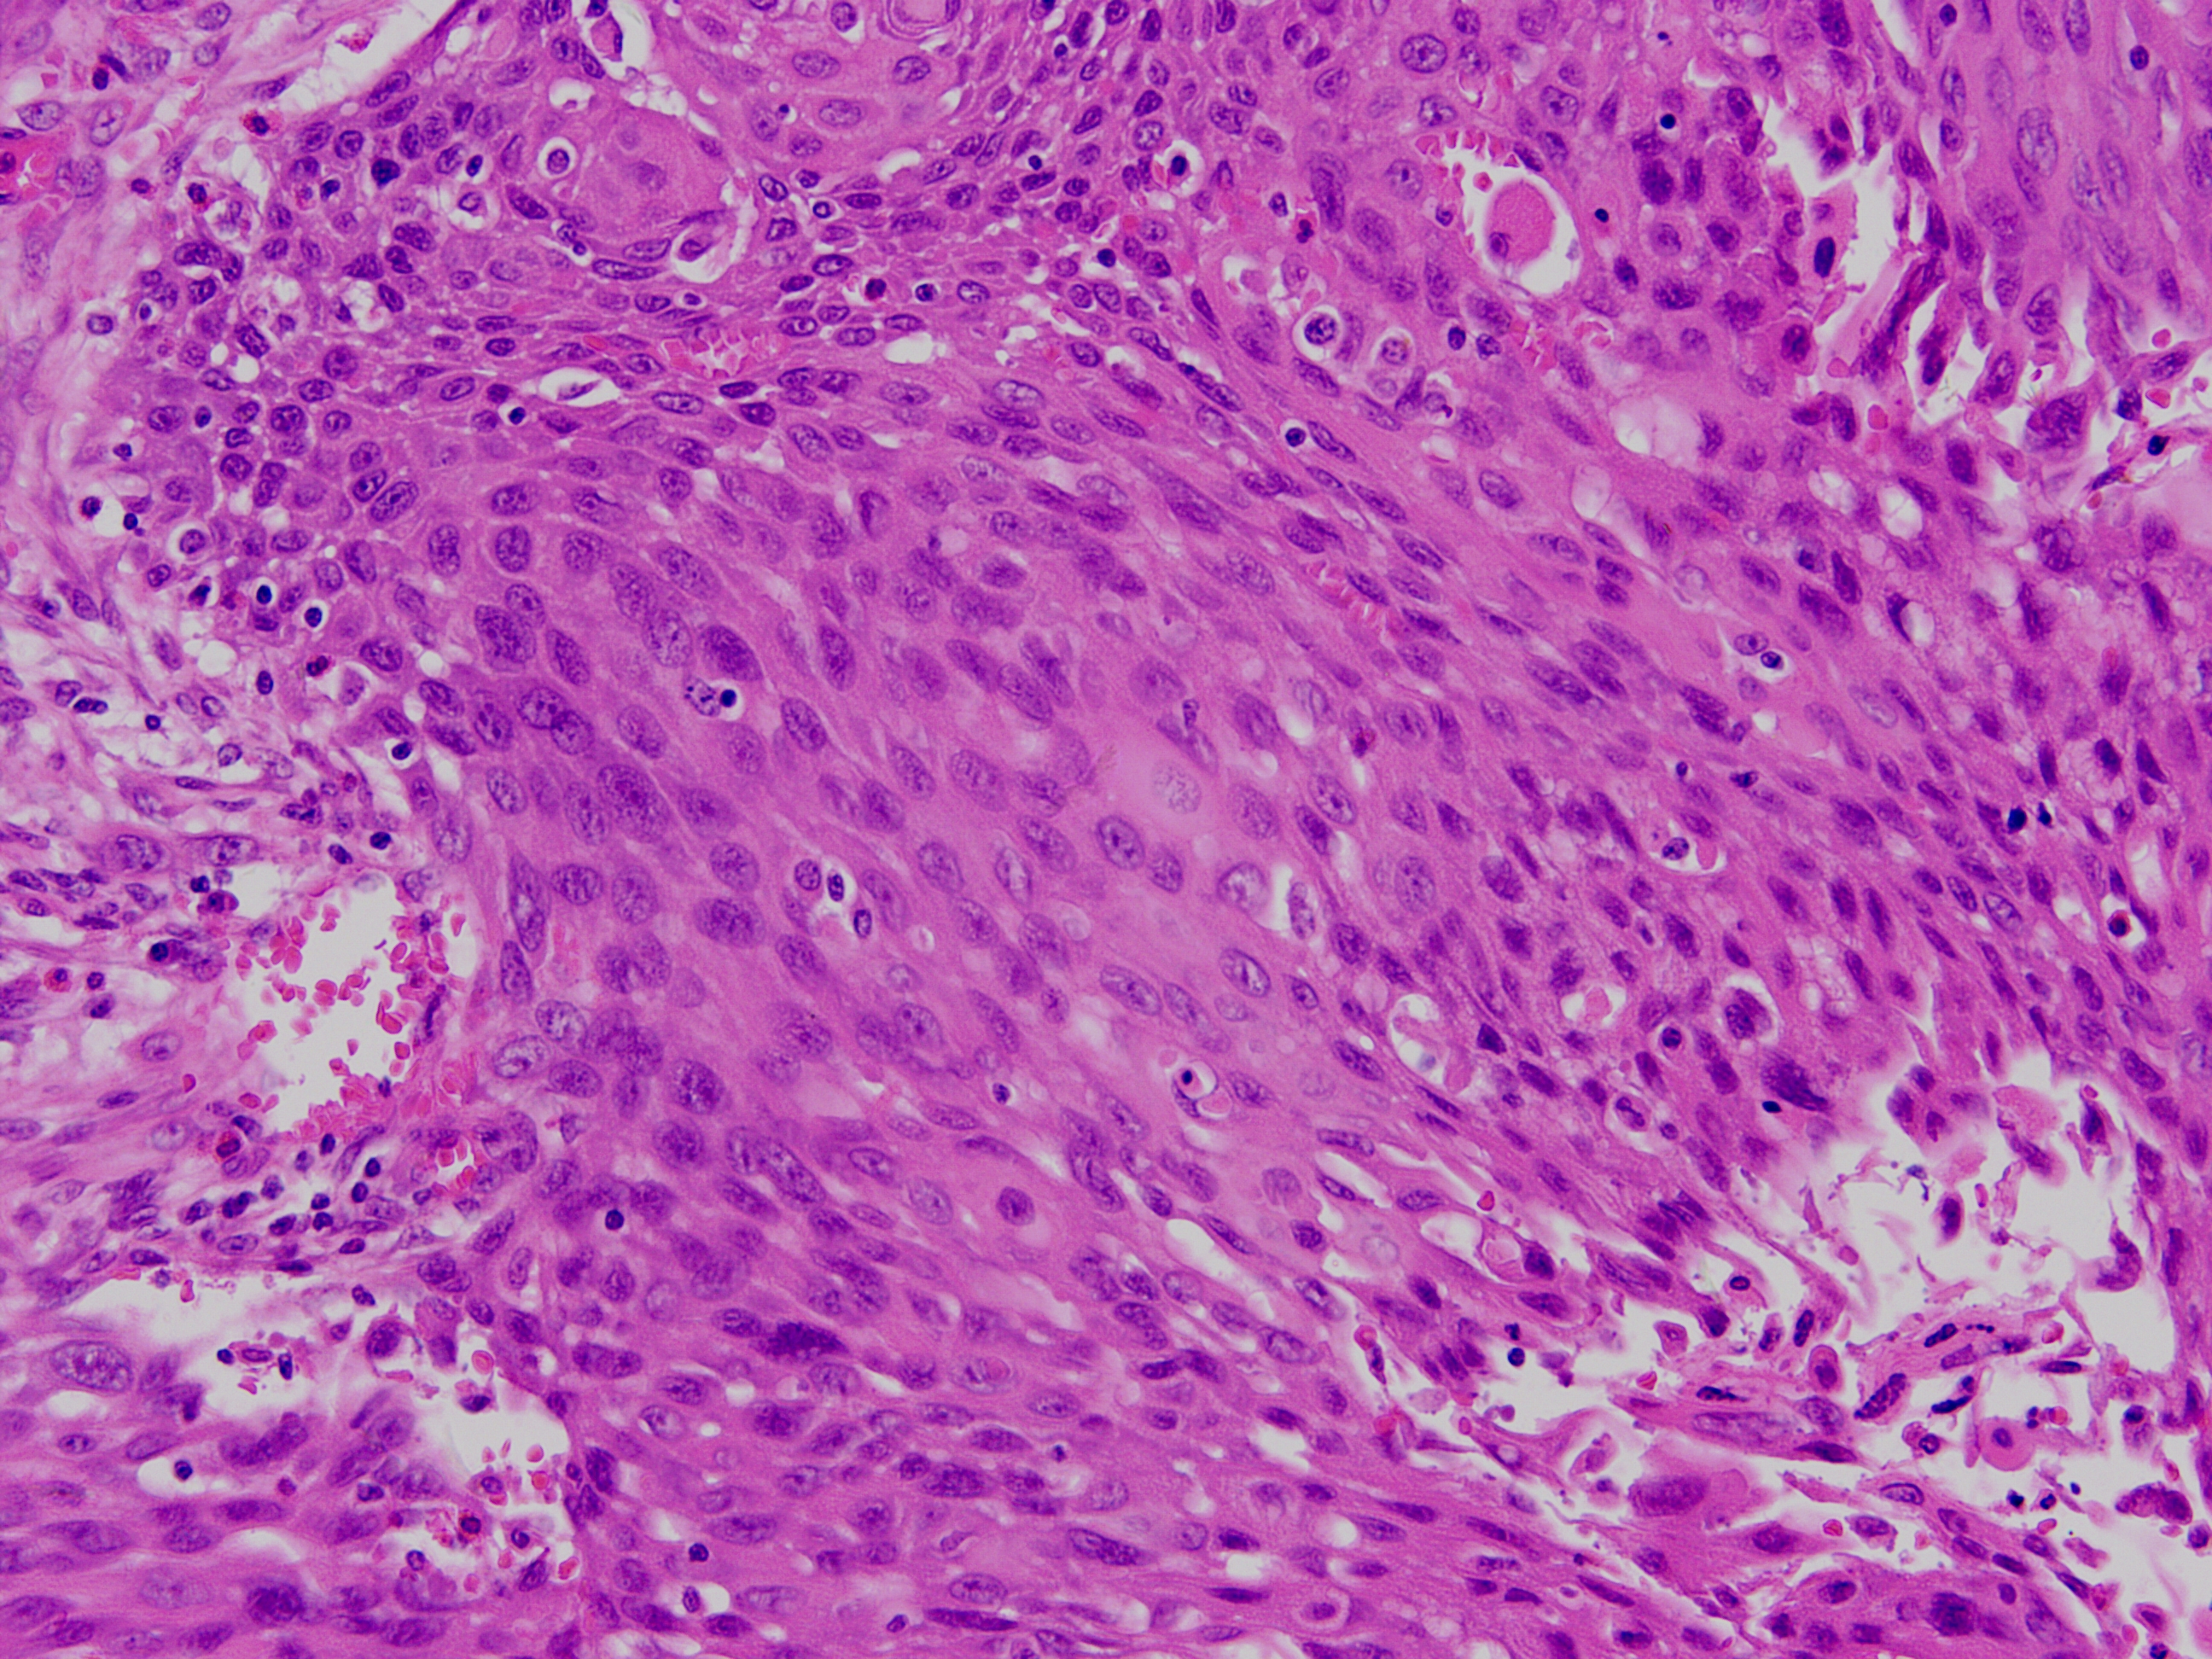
(H&E, 20× objective)
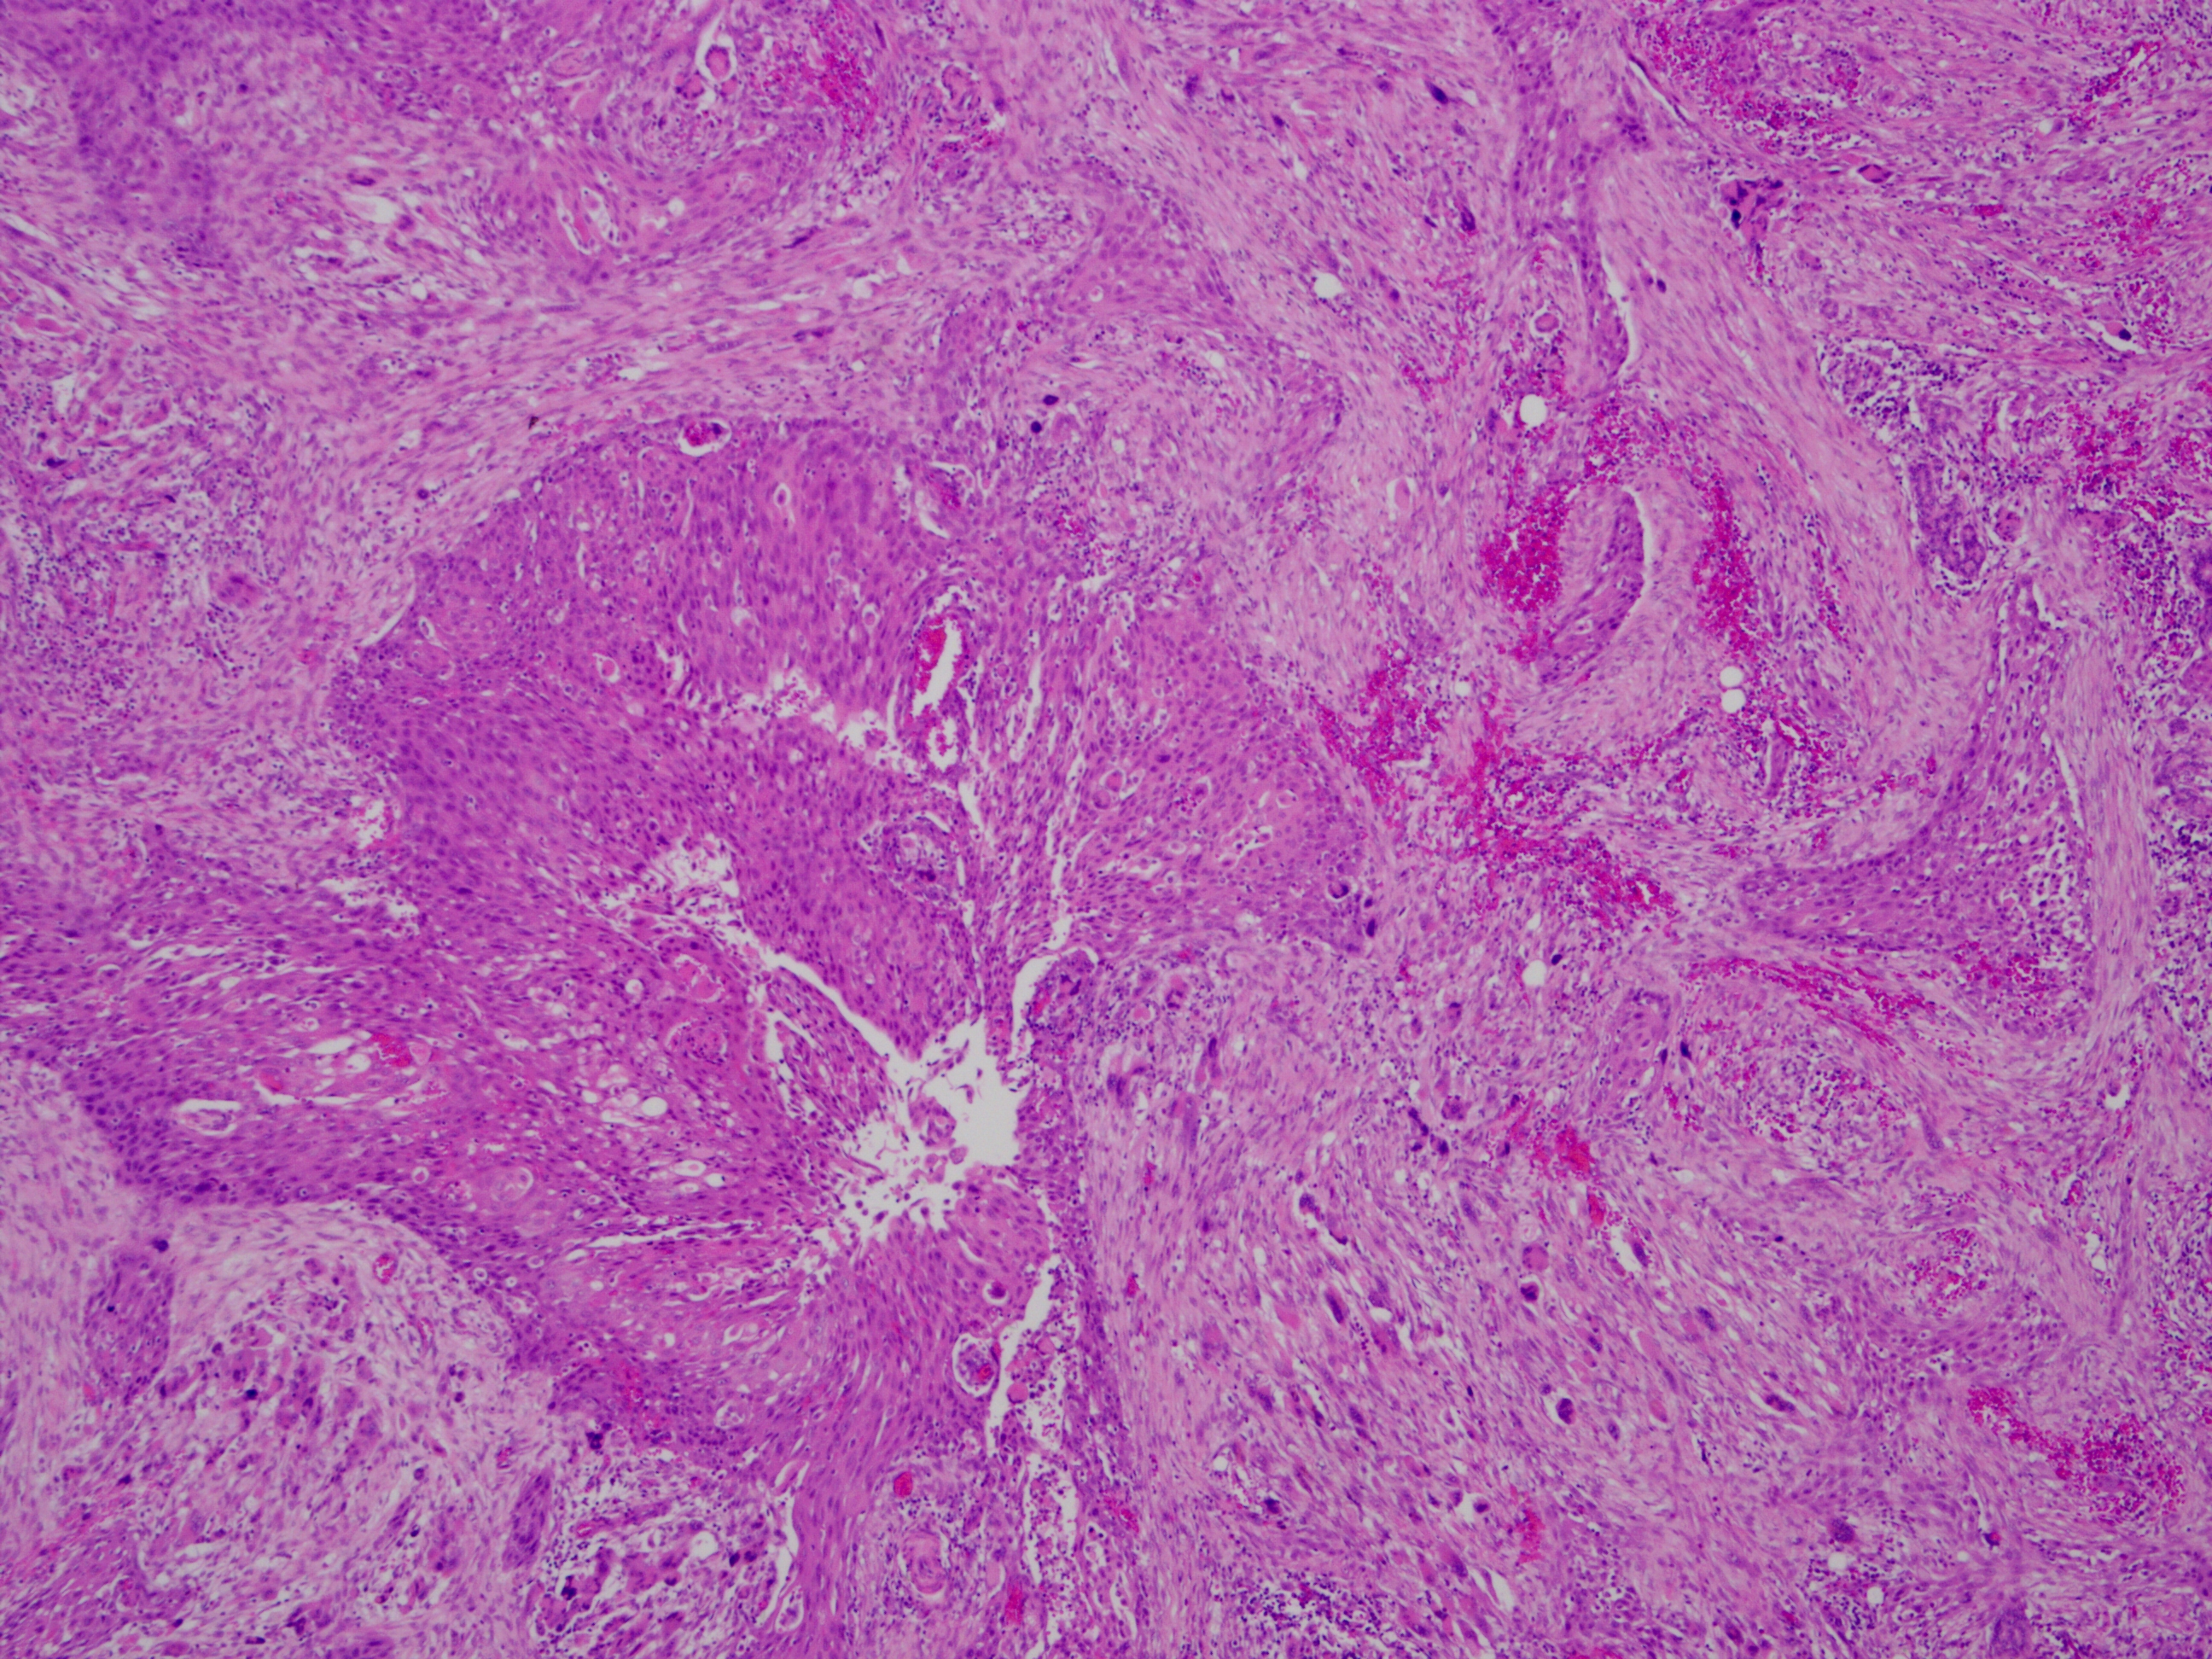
(H&E, 4× objective)
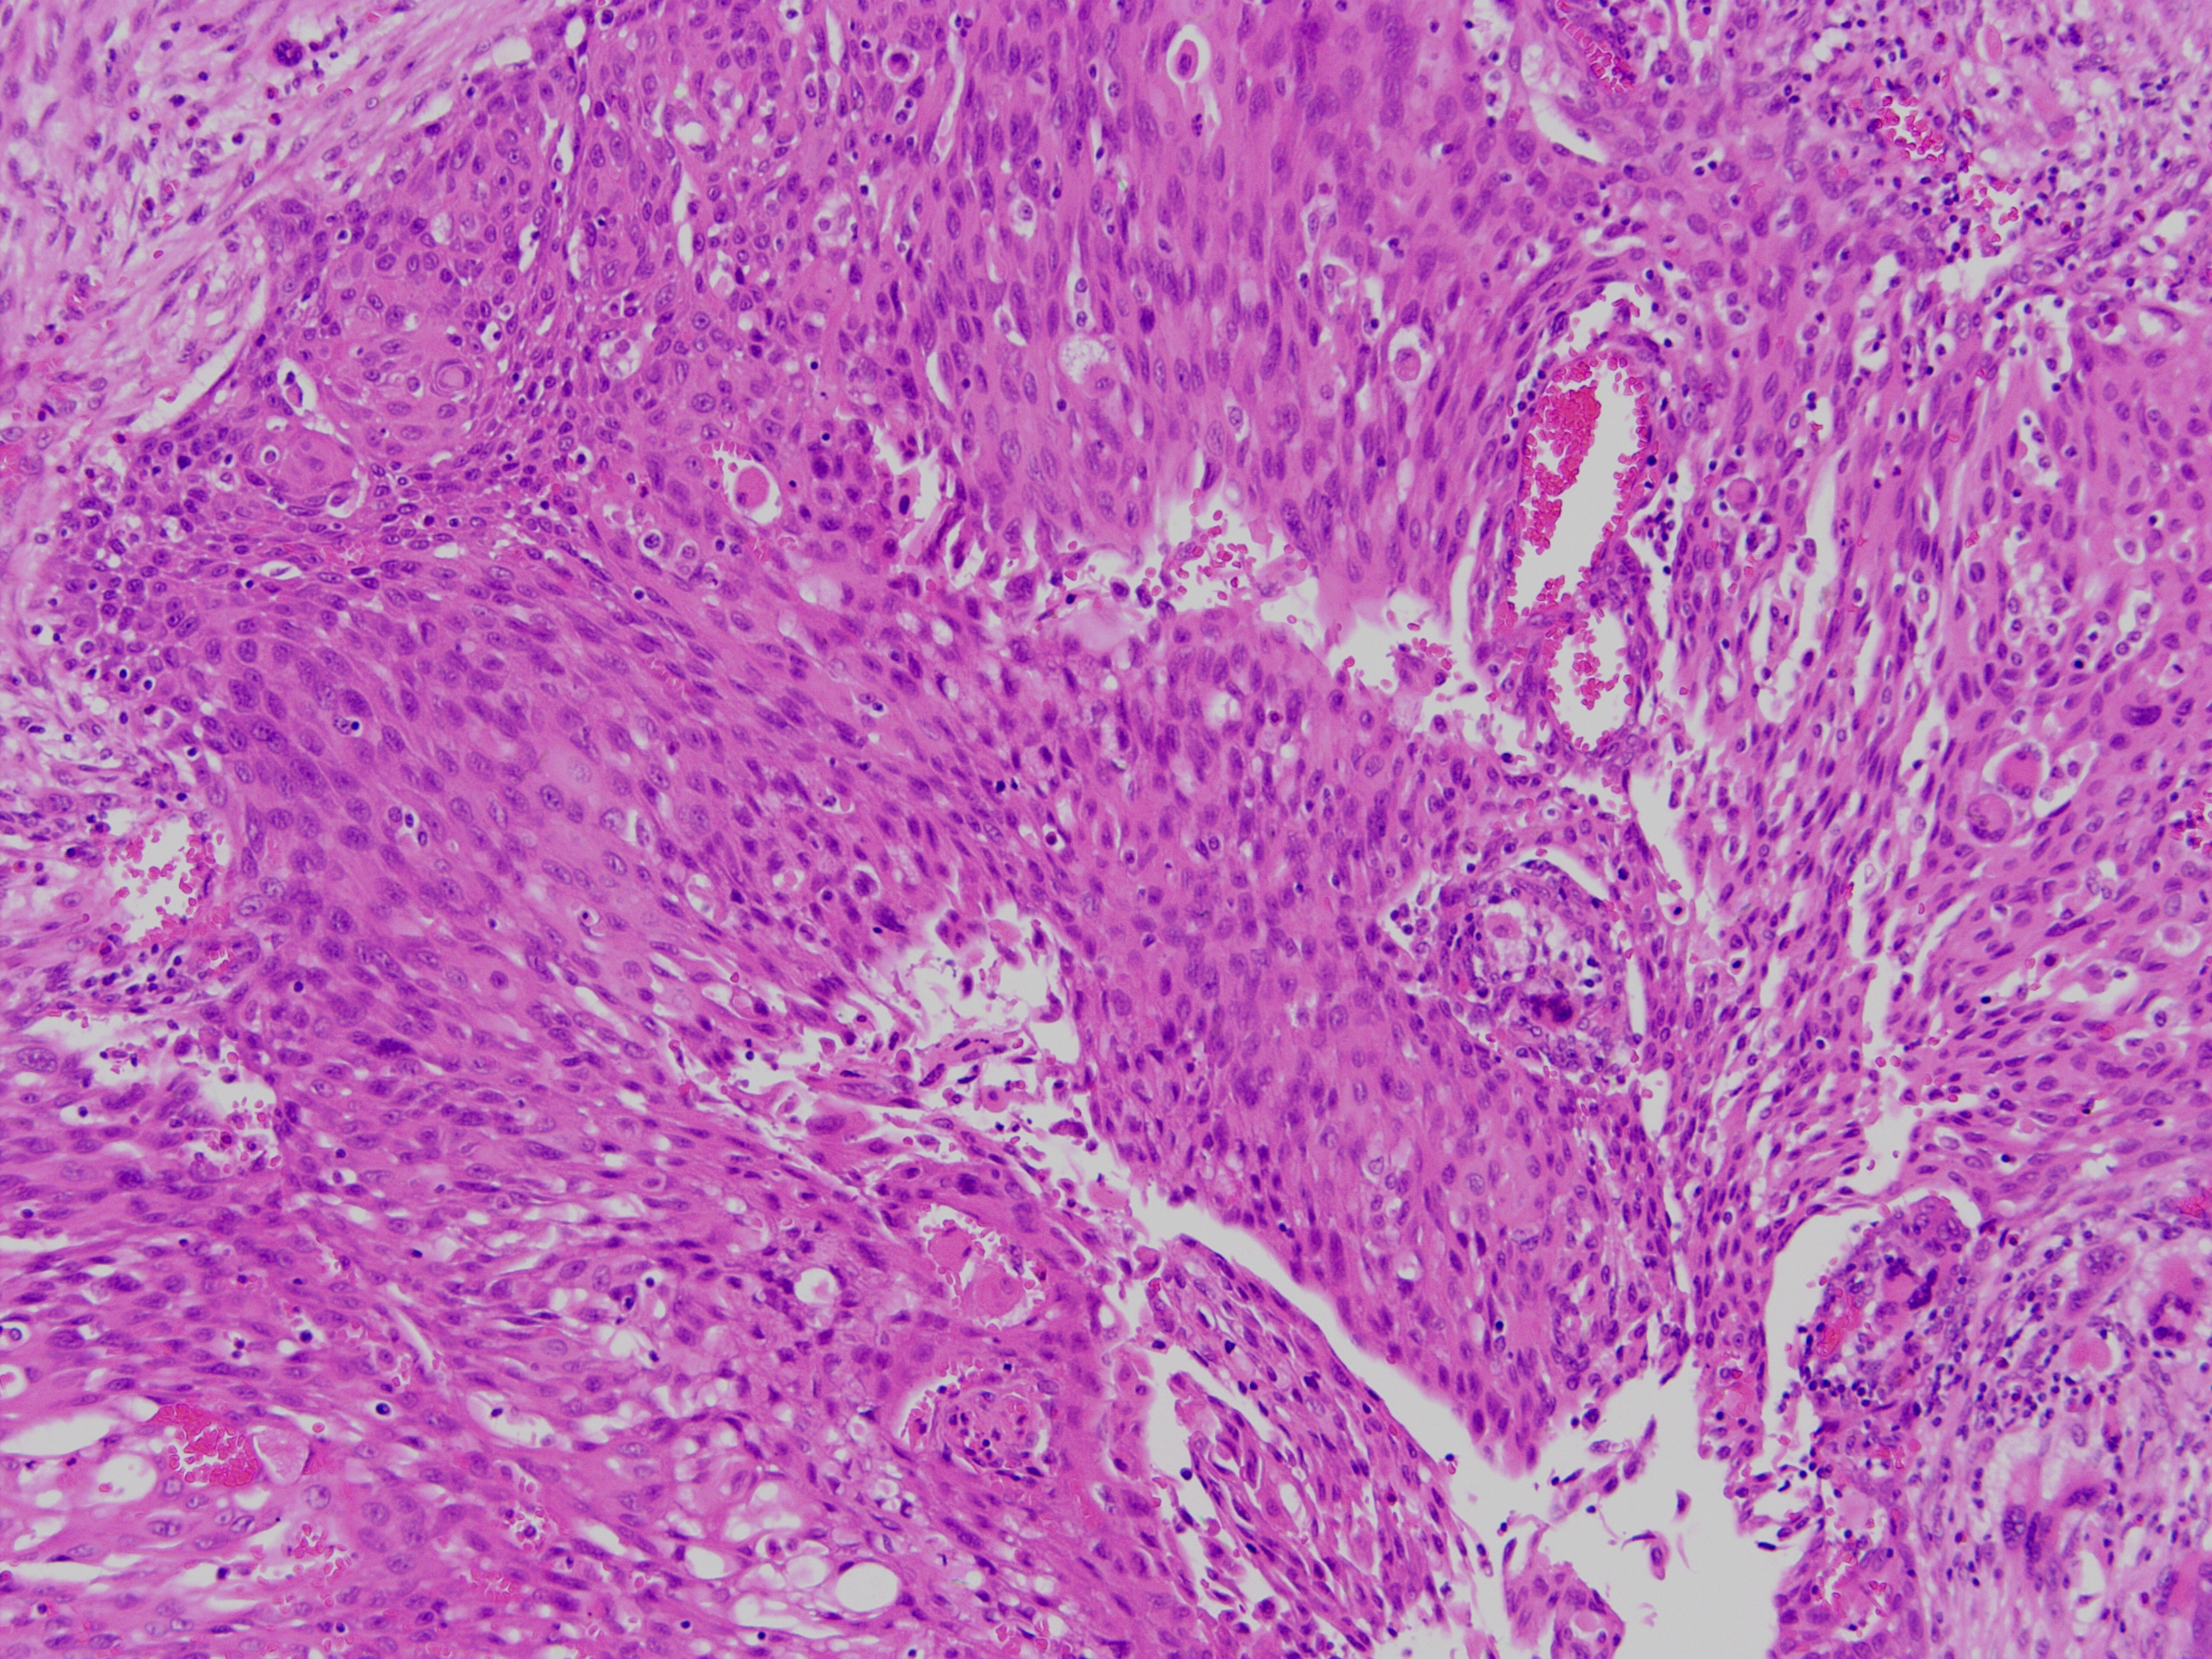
(H&E, 10× objective)
Histology of a lesion of the tongue (H&E). The pathologist photographed the center of the lesion.
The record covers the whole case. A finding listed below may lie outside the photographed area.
{
  "diagnosis": "squamous cell carcinoma",
  "differentiation": "moderately differentiated",
  "recorded_in_chart": {
    "vascular_invasion": false,
    "perineural_invasion": true,
    "lymph_node_metastasis": true,
    "resection_margin": "negative"
  }
}